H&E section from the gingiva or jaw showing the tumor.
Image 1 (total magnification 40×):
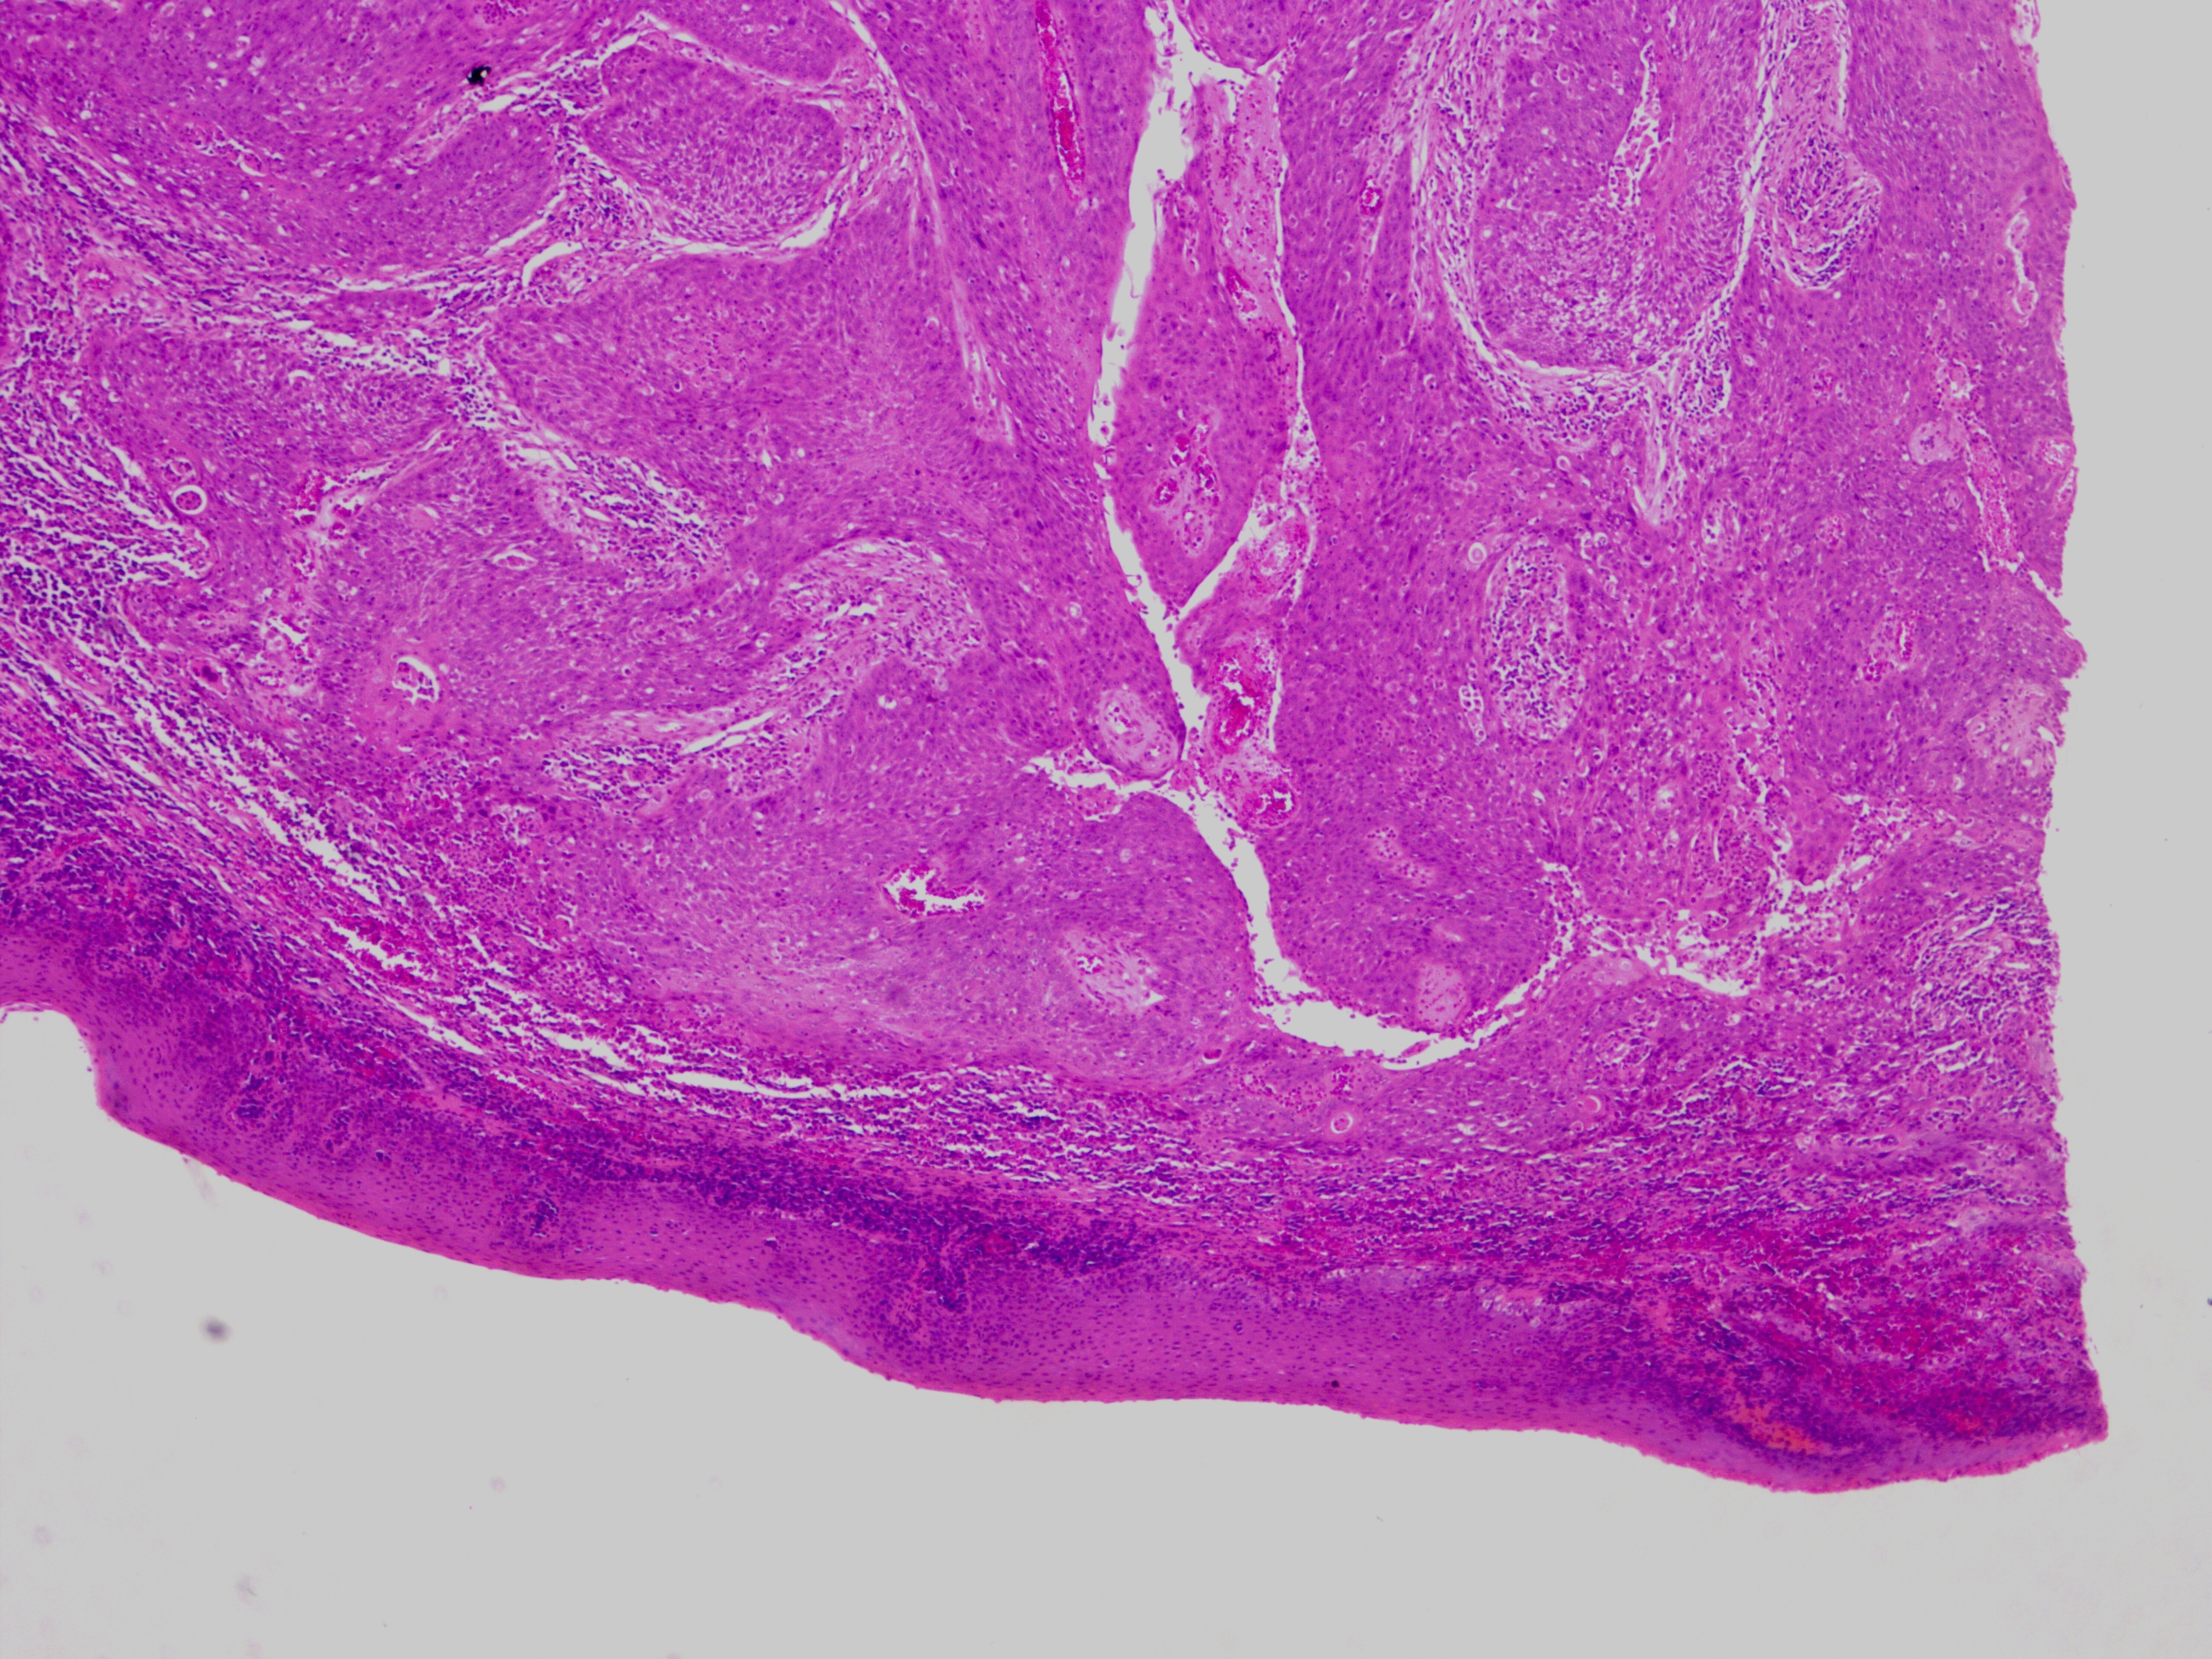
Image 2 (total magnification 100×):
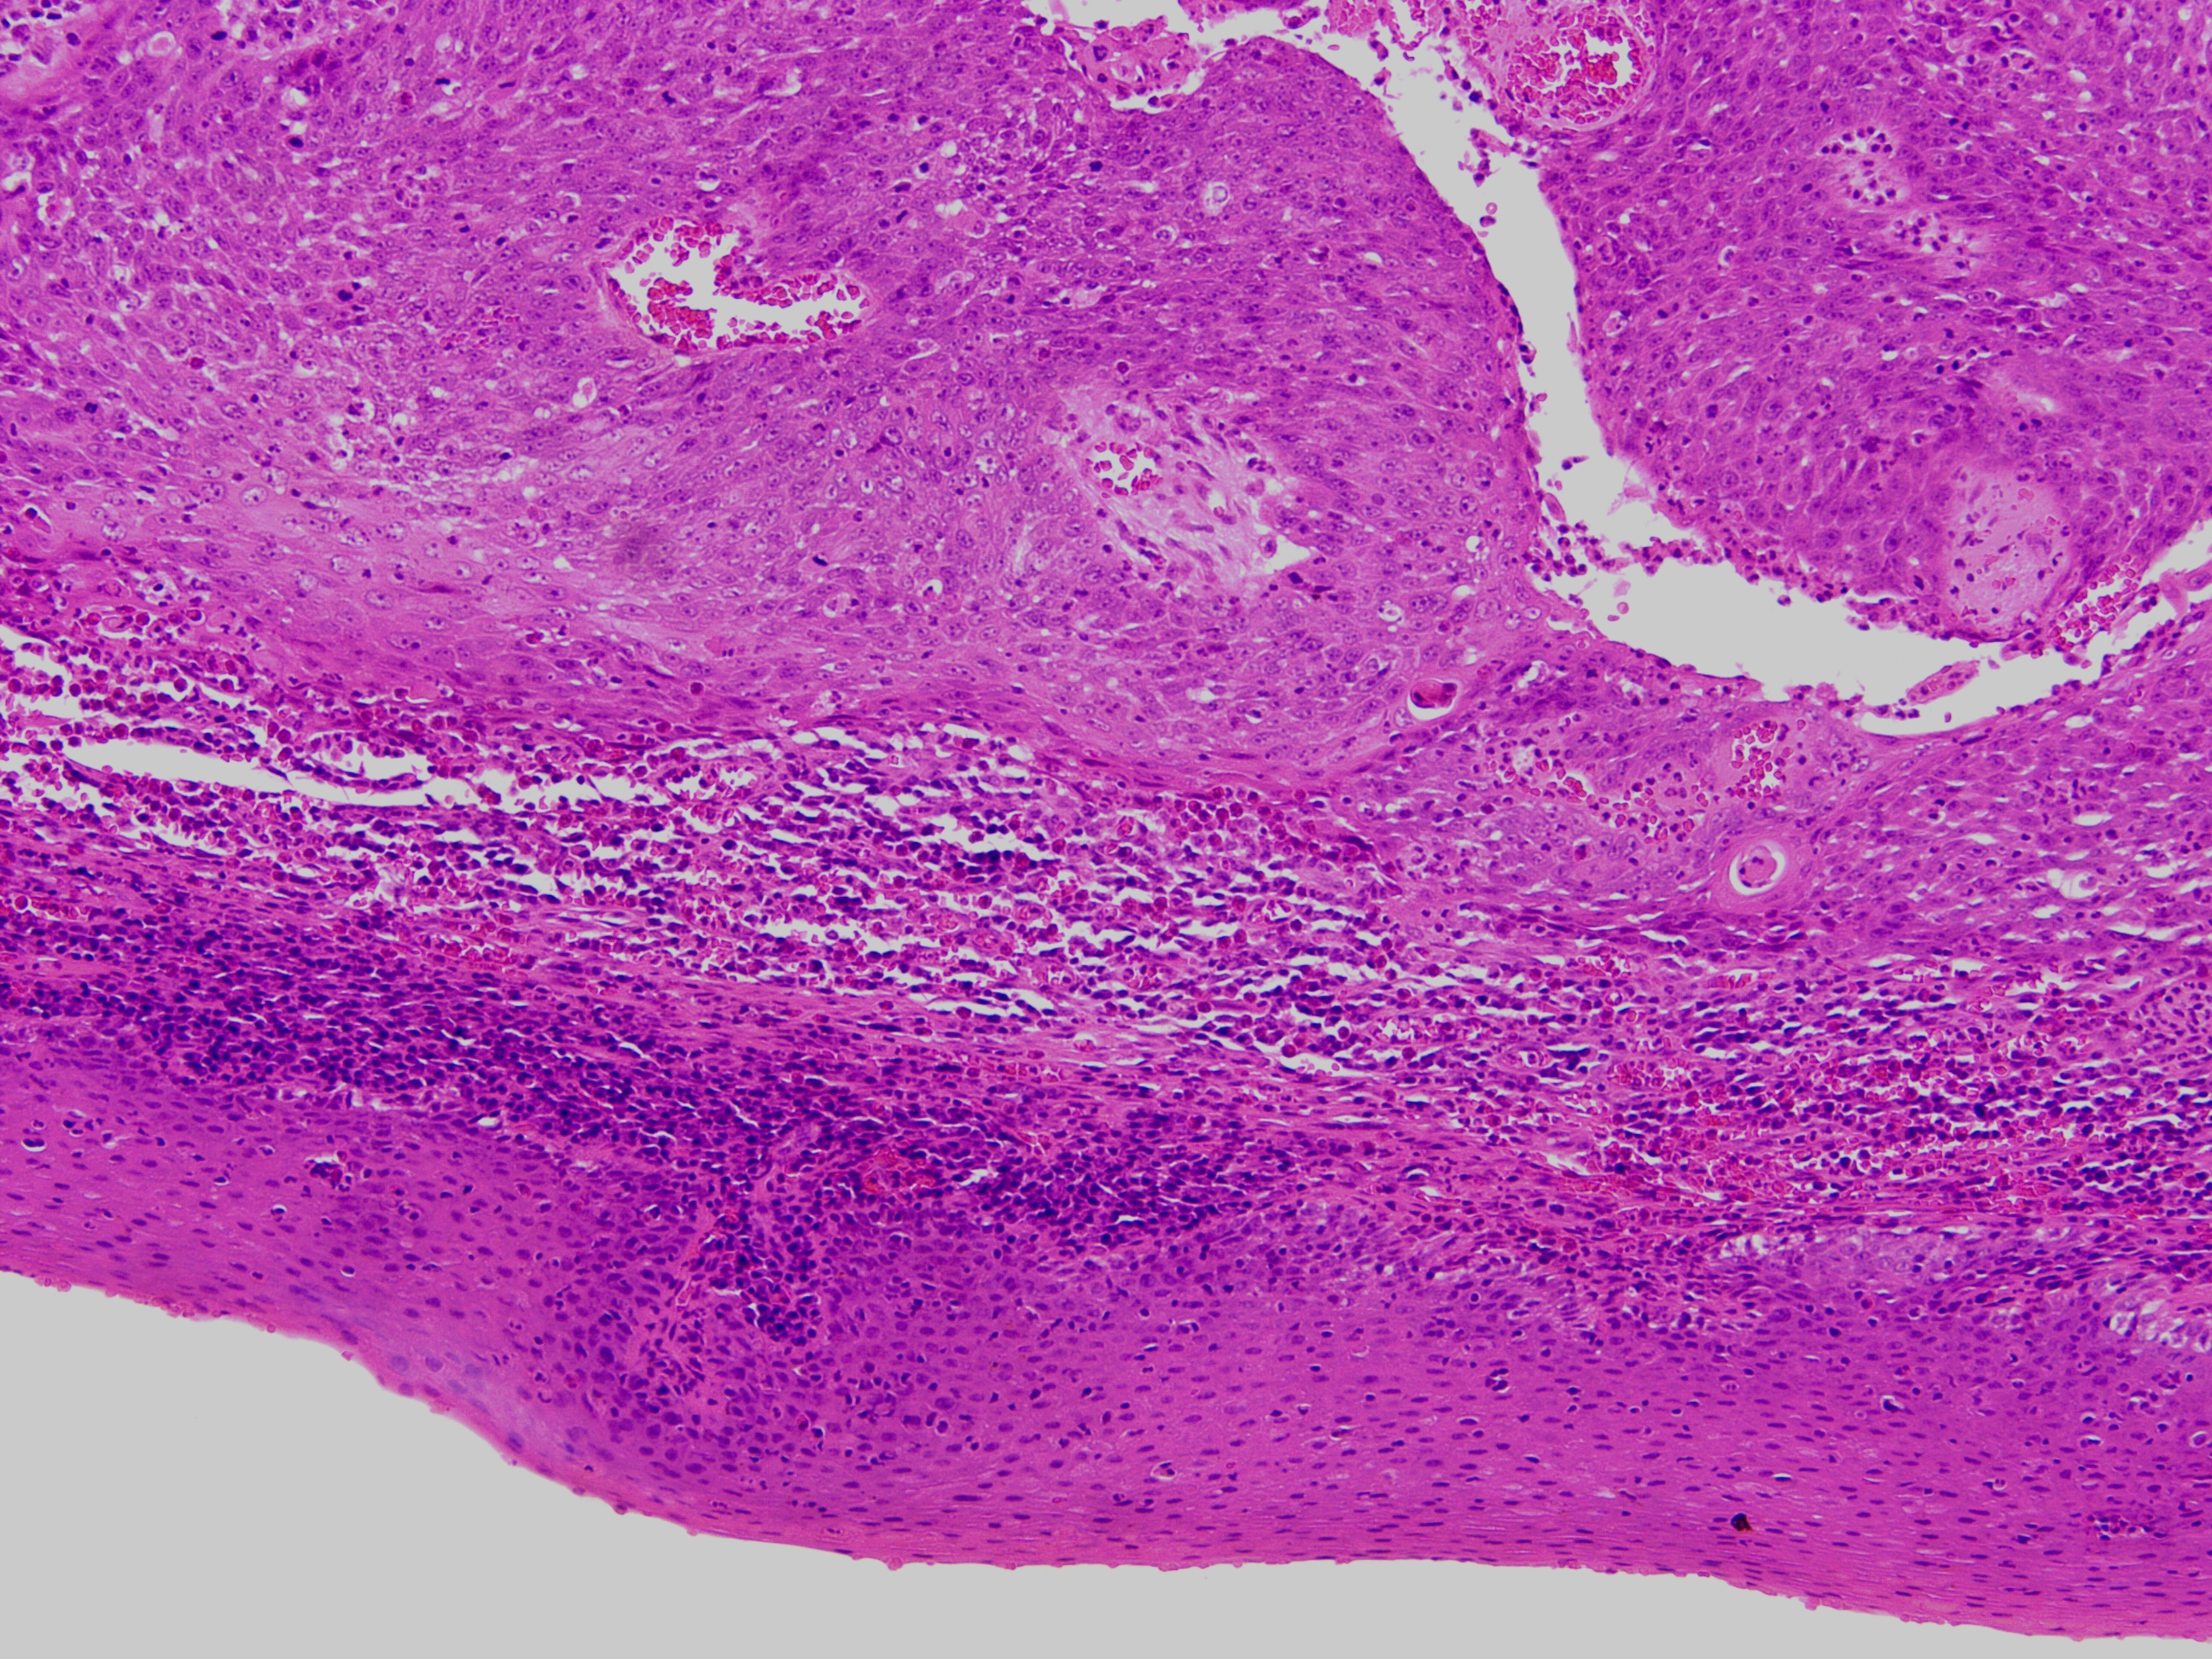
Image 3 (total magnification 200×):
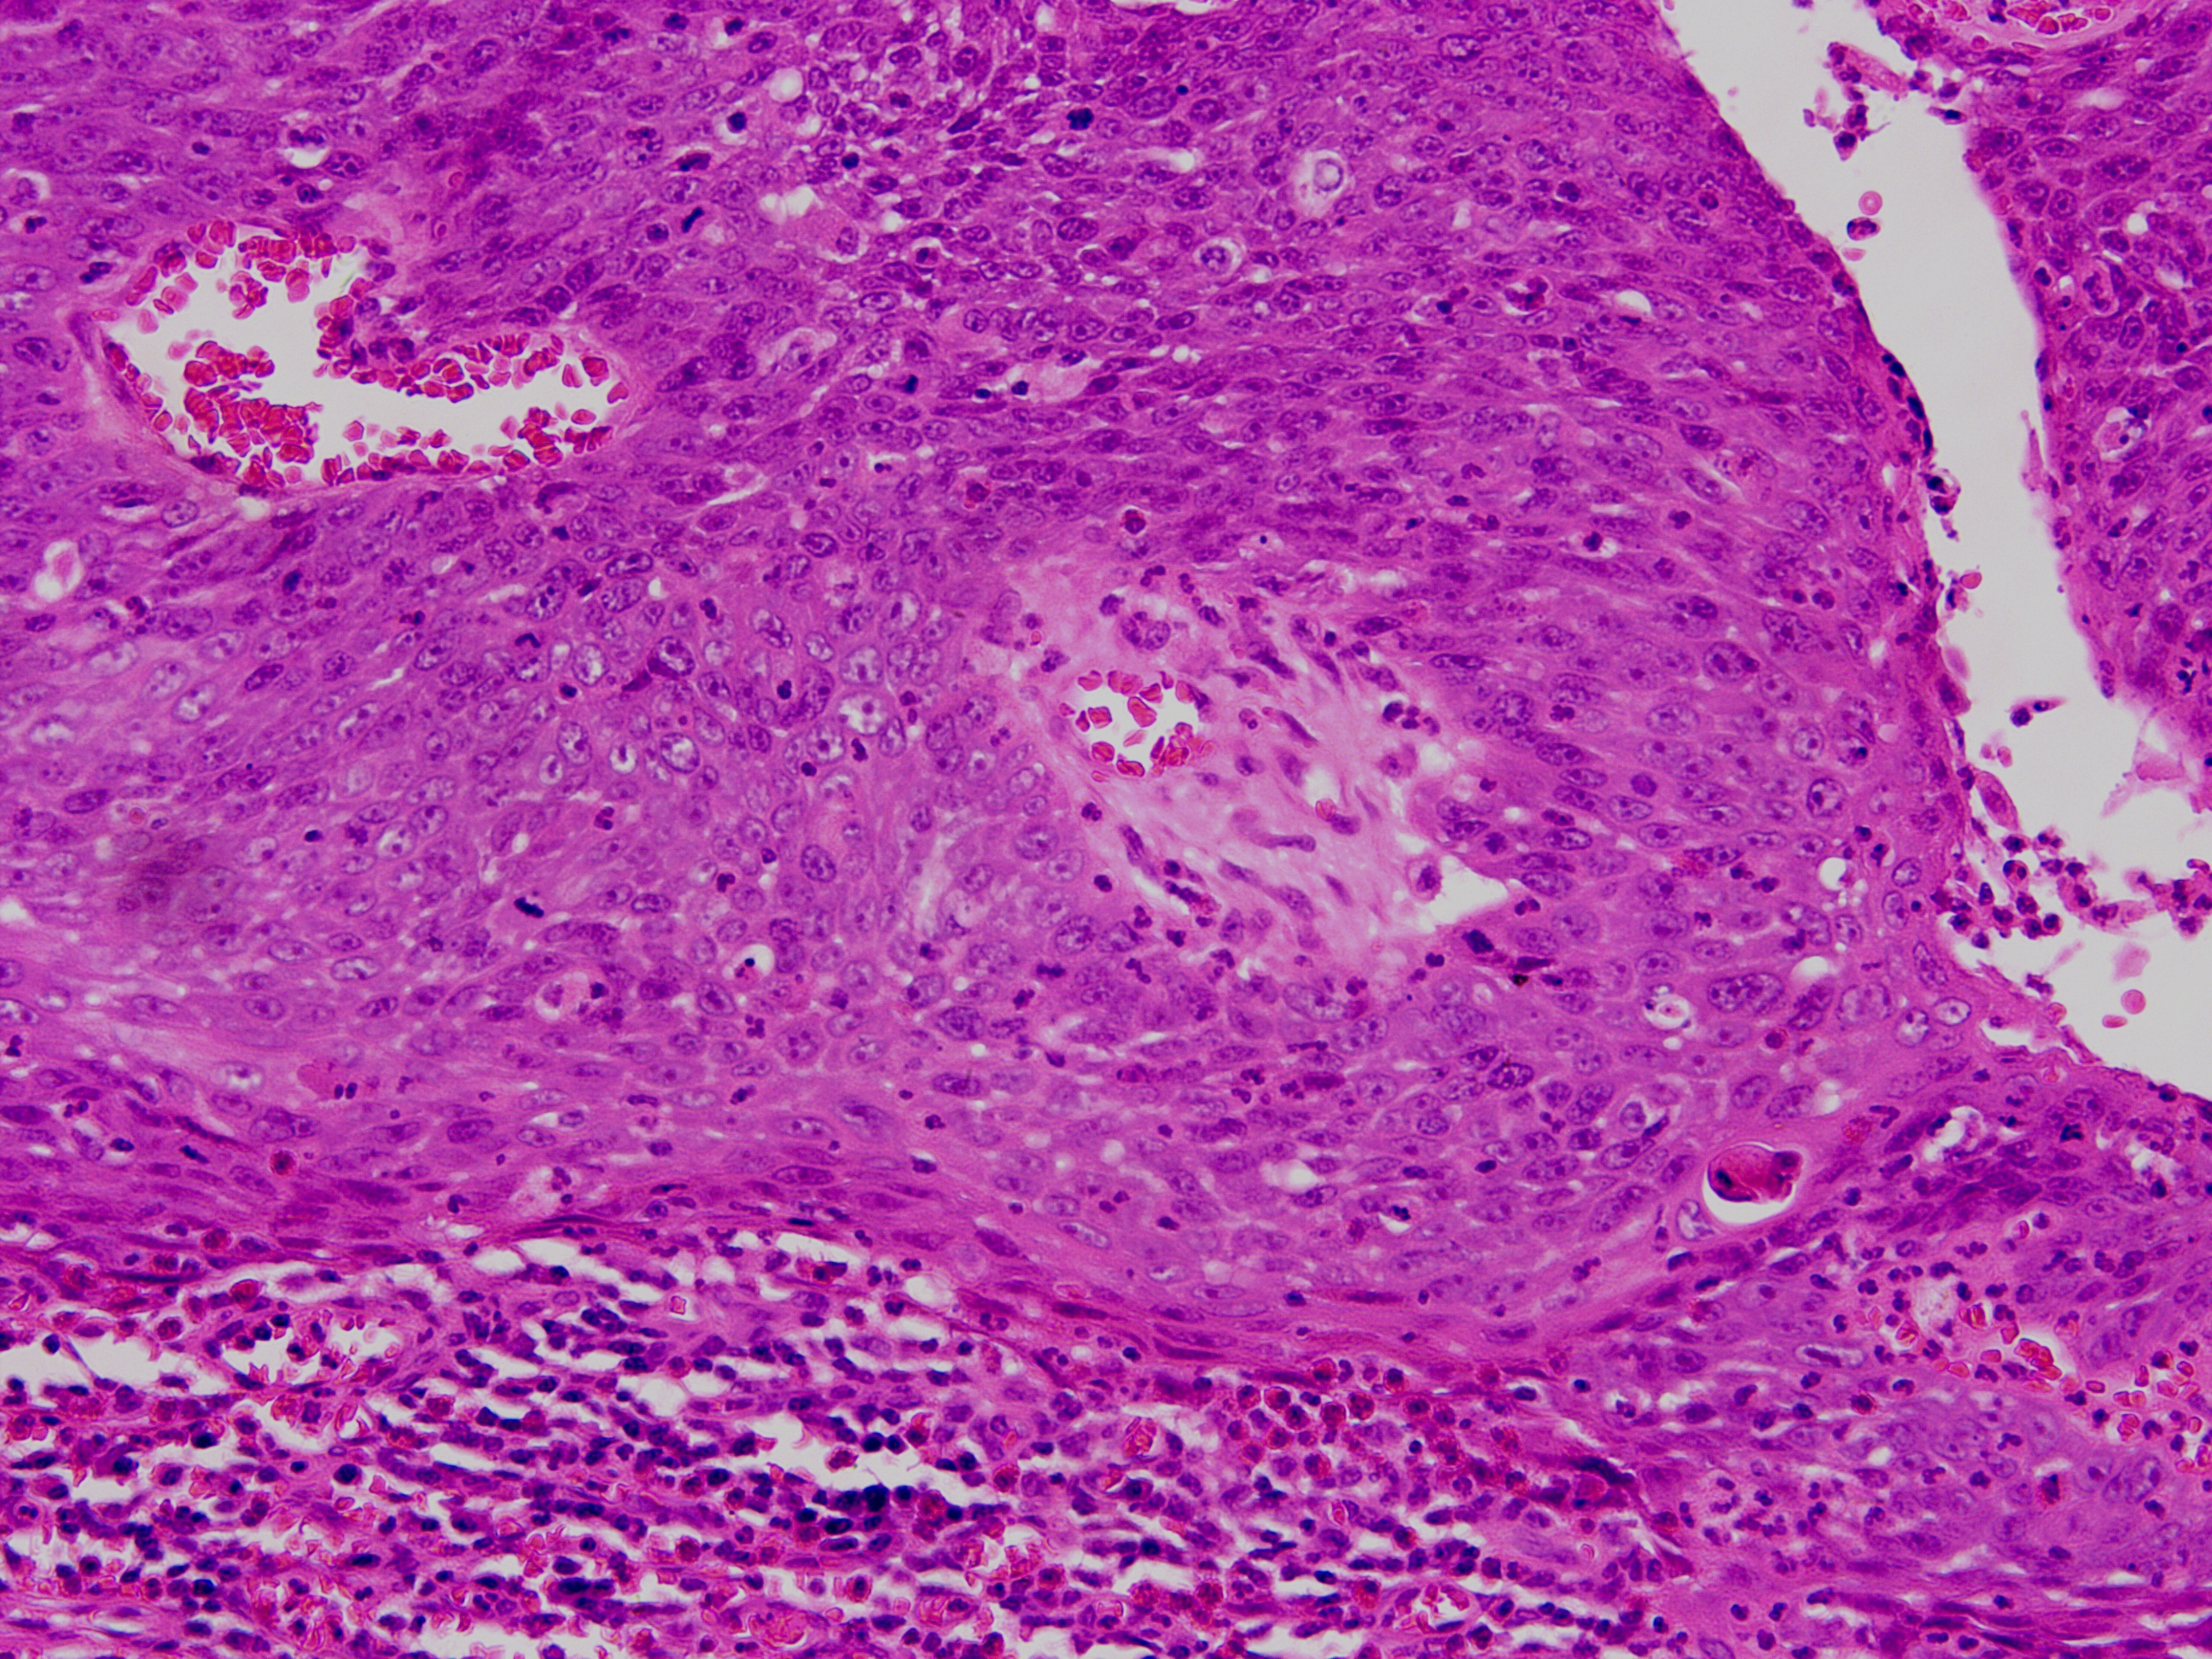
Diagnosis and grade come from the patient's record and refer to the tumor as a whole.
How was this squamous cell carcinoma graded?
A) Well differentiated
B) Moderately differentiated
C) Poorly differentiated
Moderately differentiated (option B).